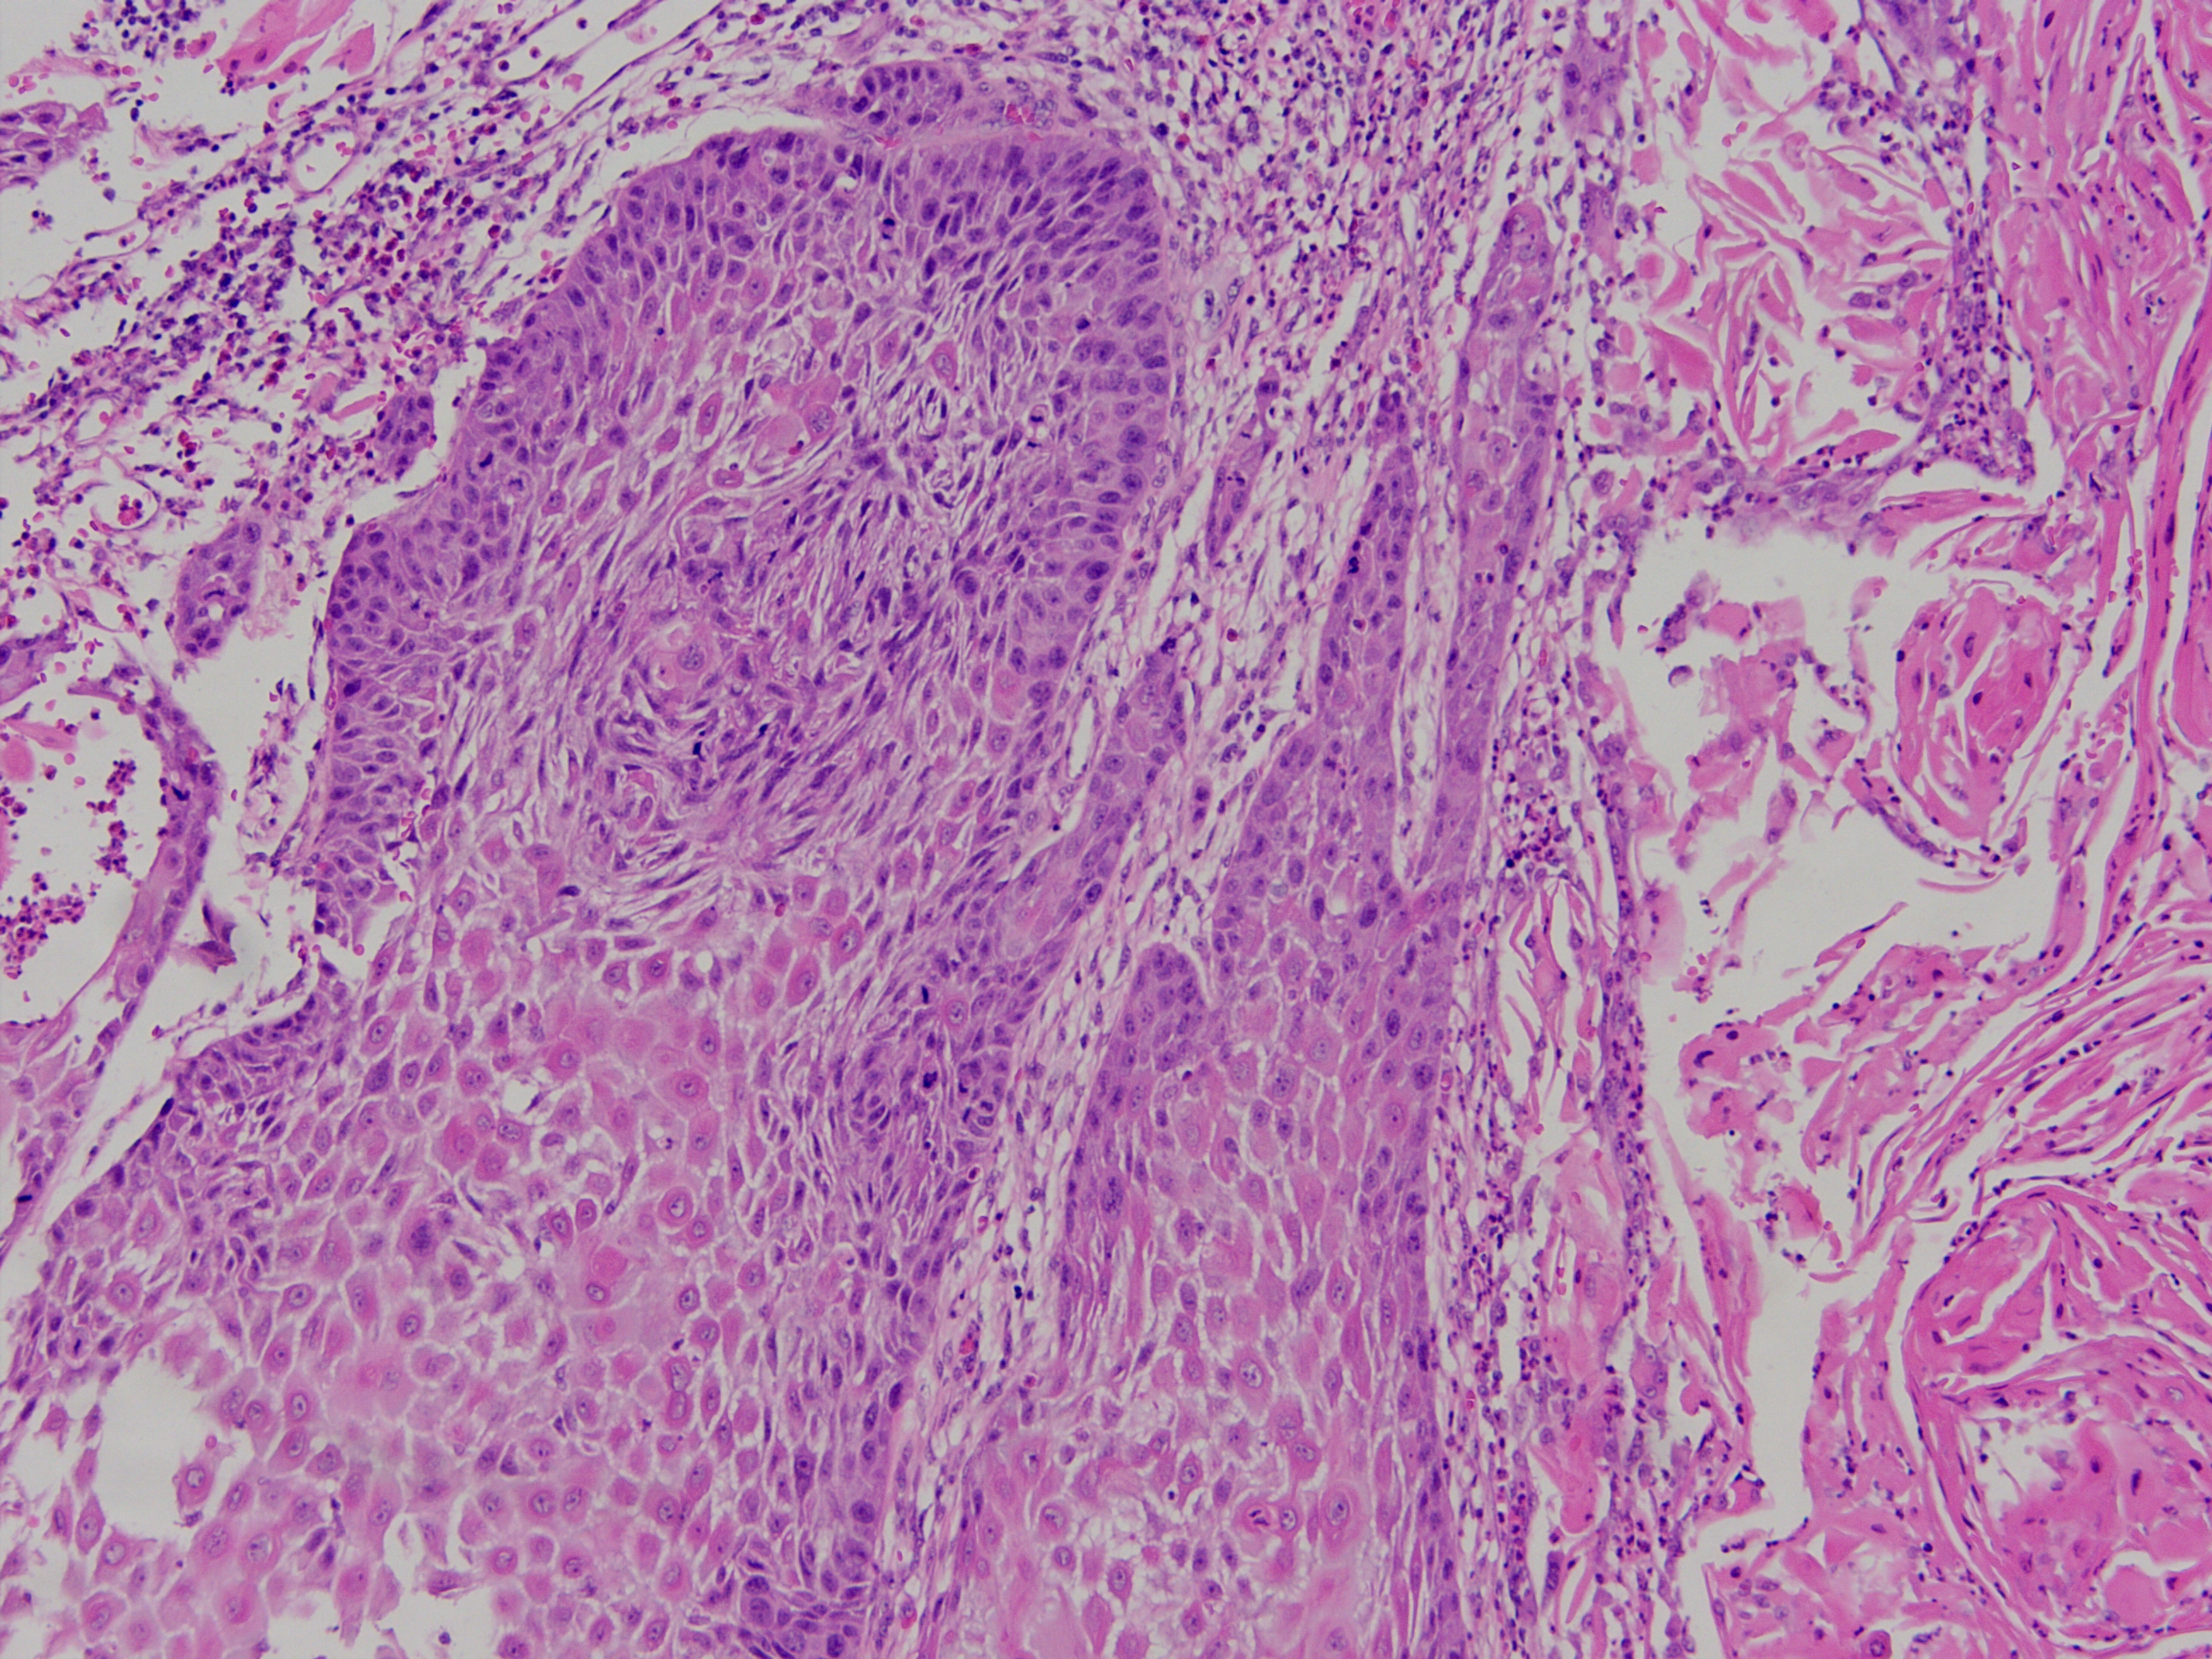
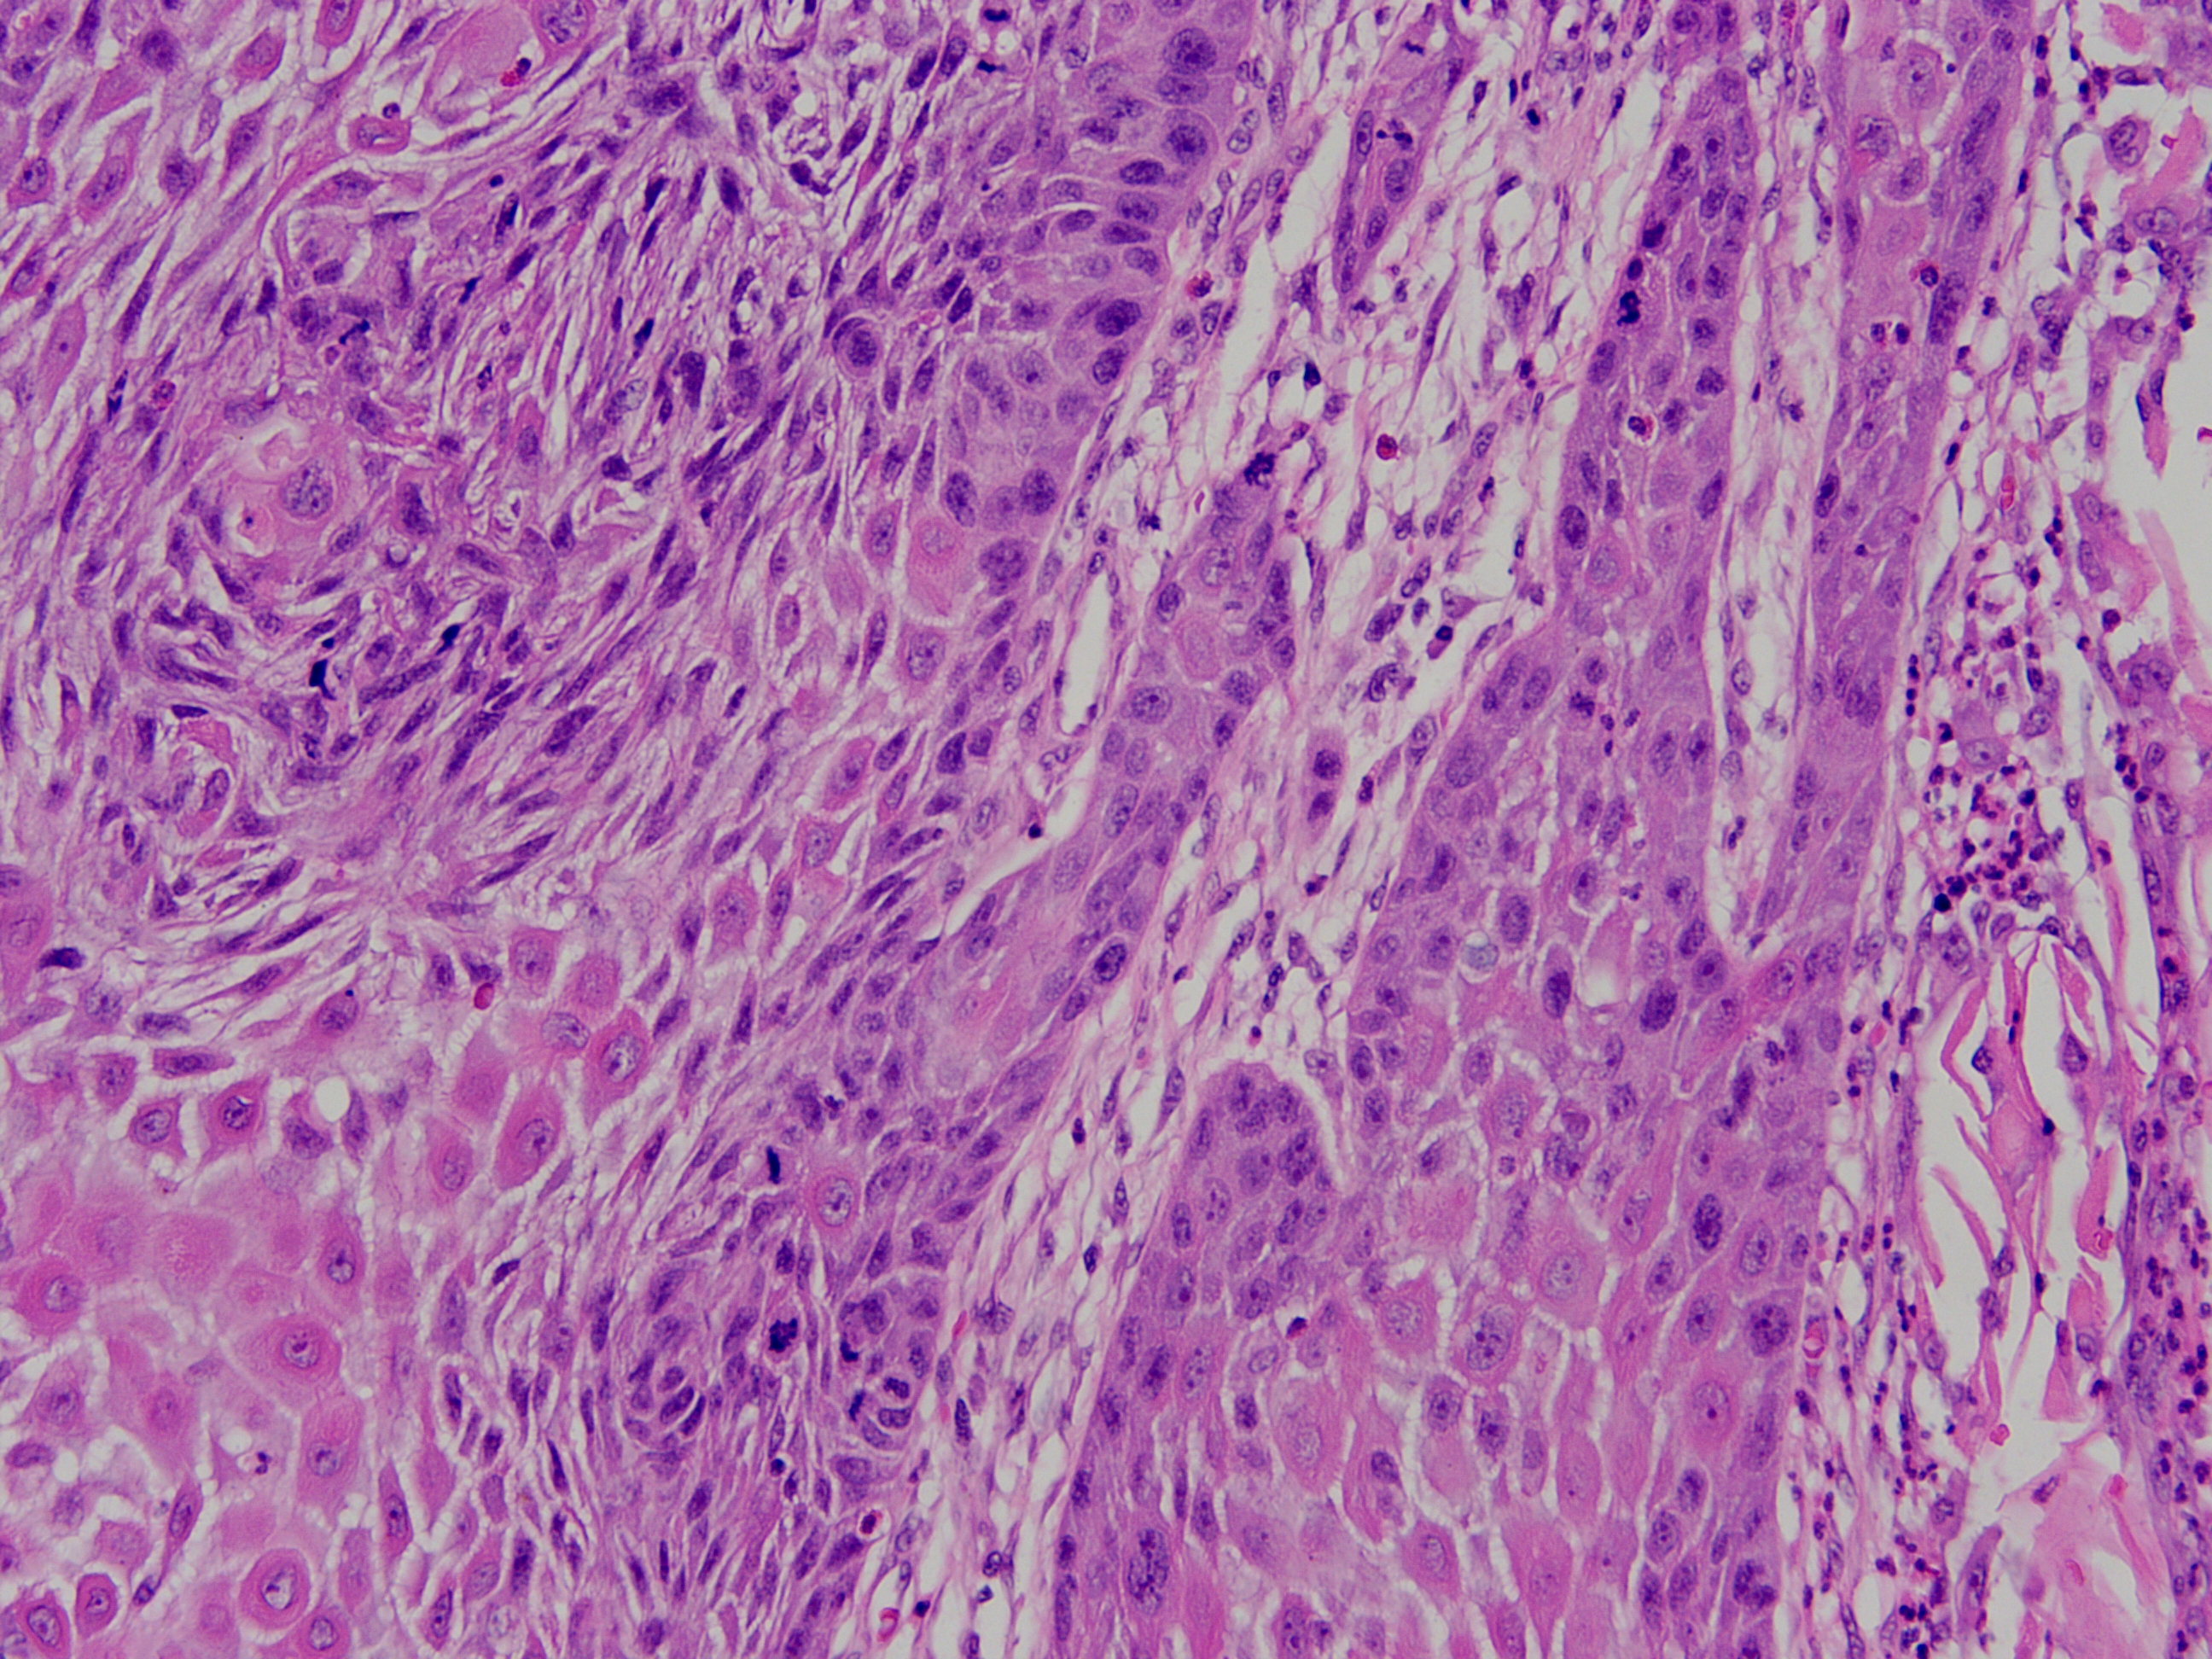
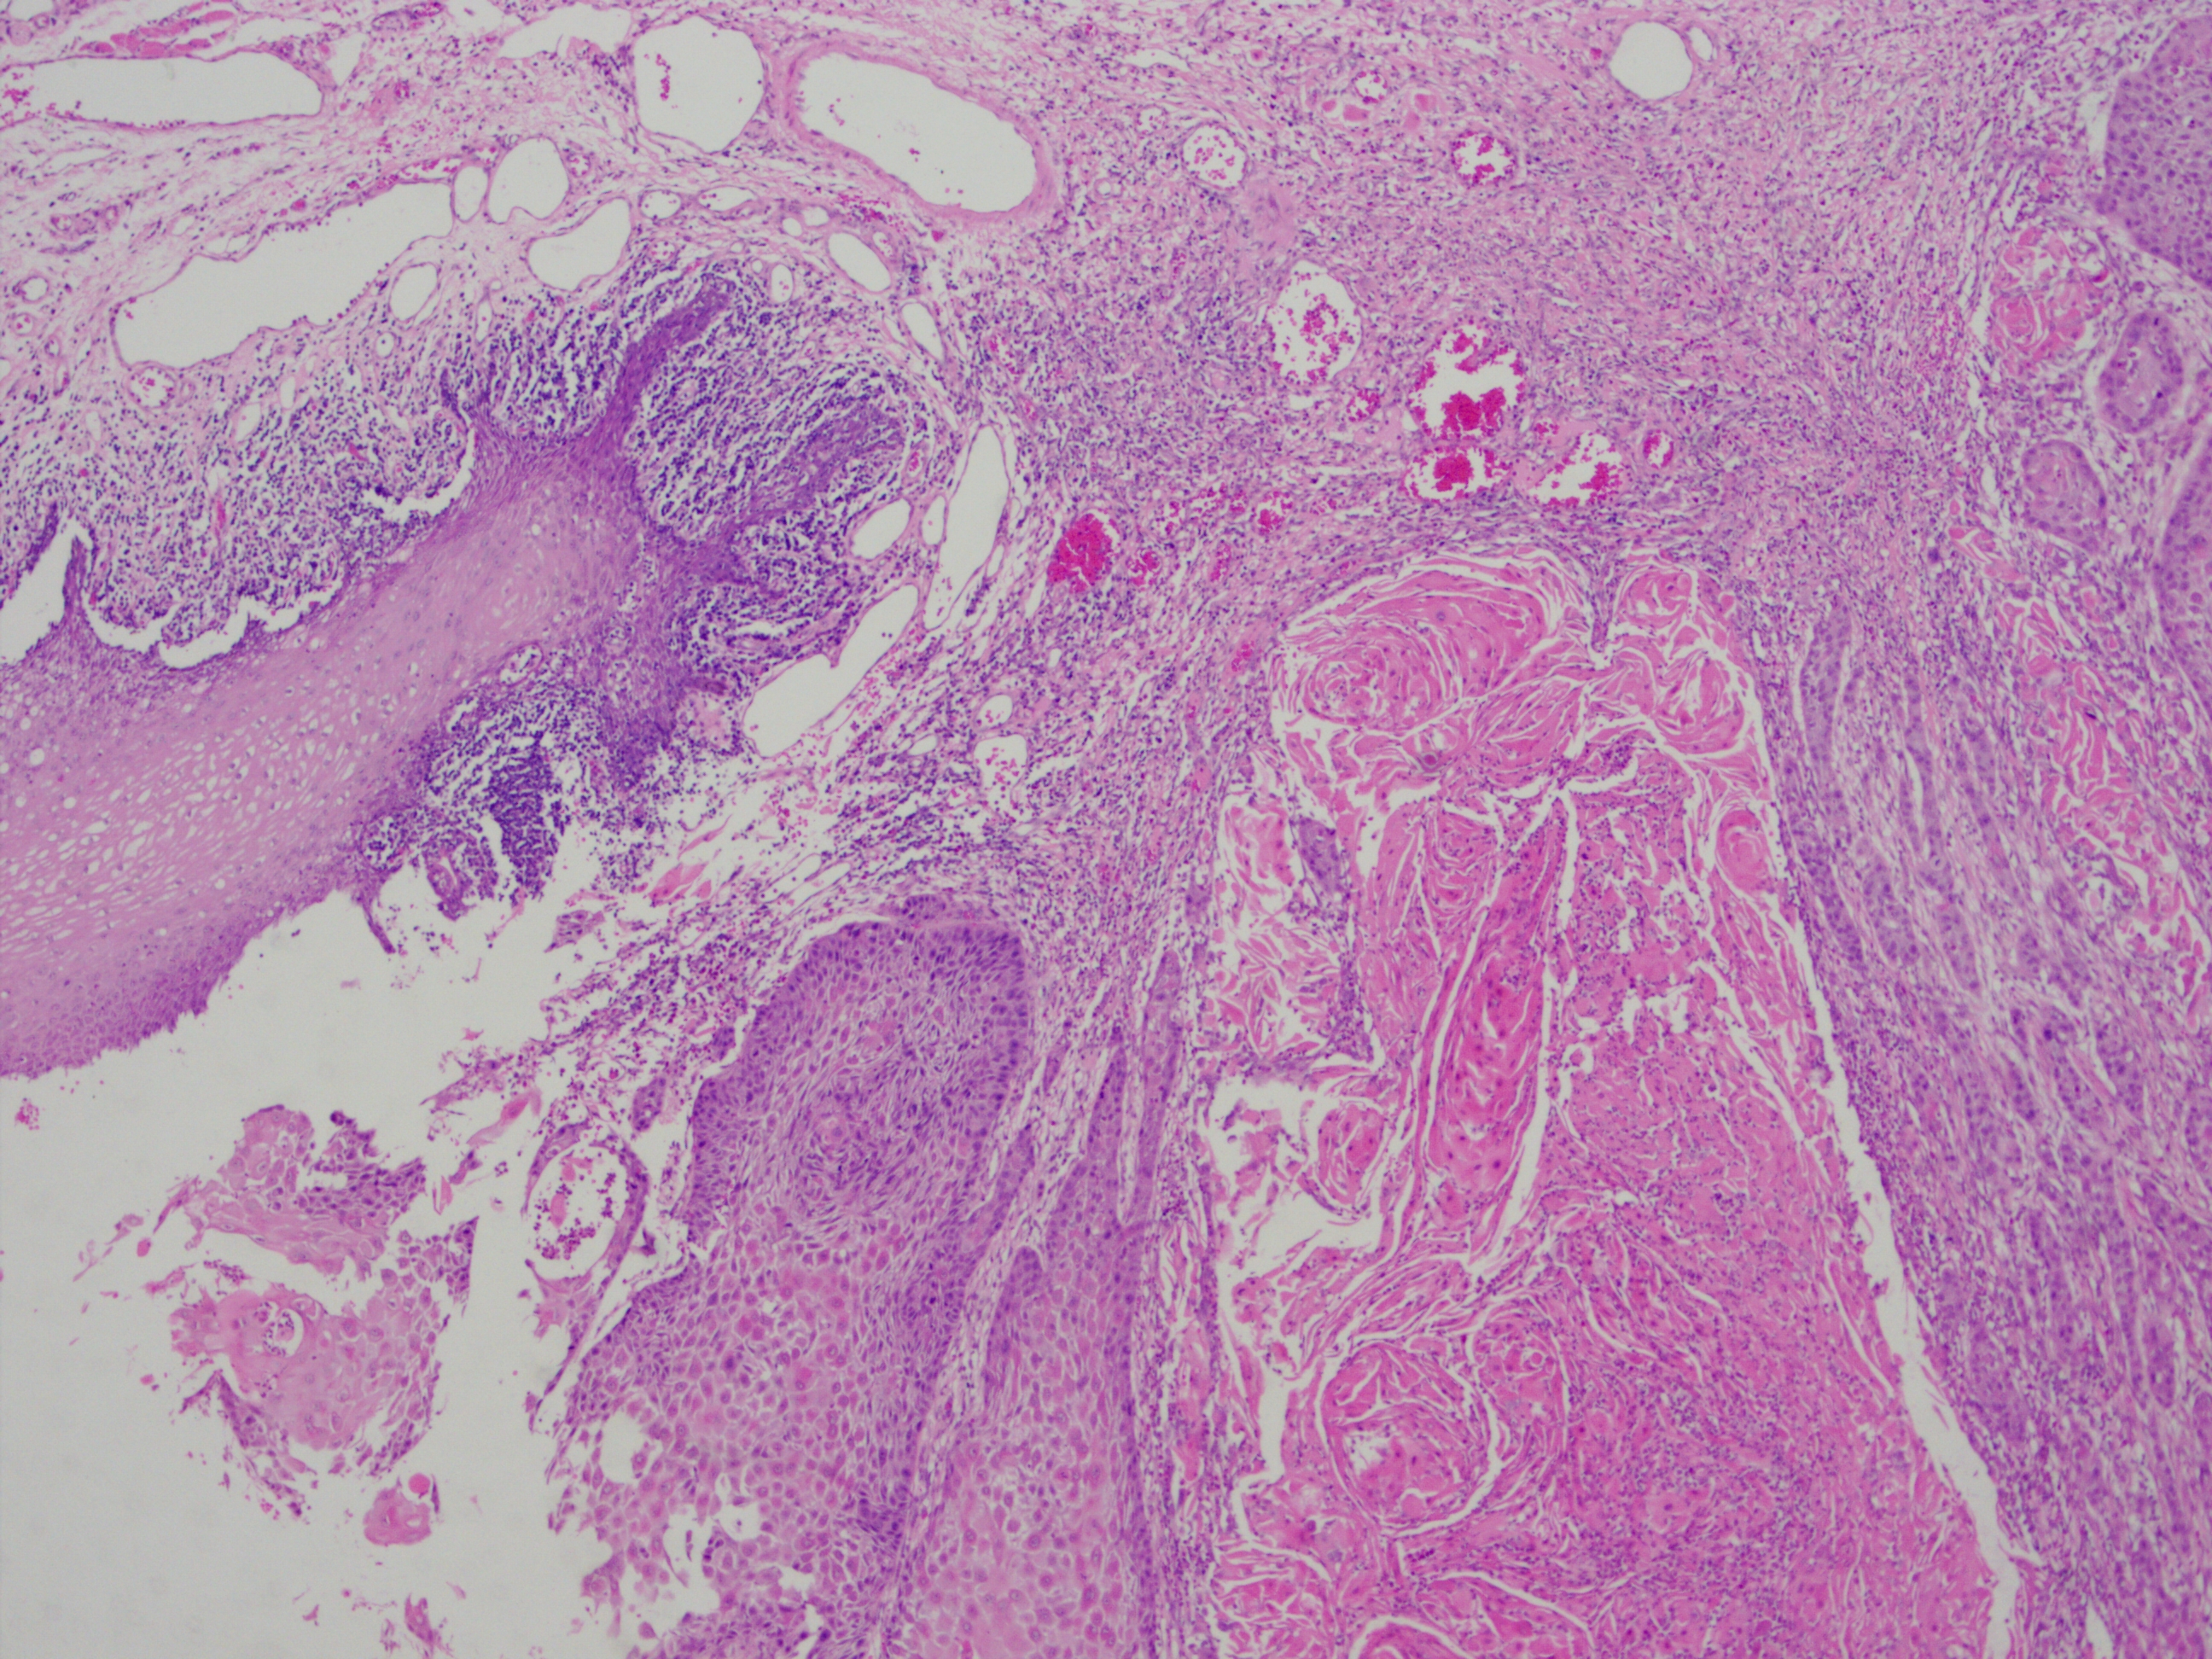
Histology of a lesion of the gingiva or jaw (H&E). The pathologist photographed the tumor at ×100, ×200 and ×40, in that order.
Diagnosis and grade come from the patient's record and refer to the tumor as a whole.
Diagnosis: oral squamous cell carcinoma
Histologic grade: well differentiated